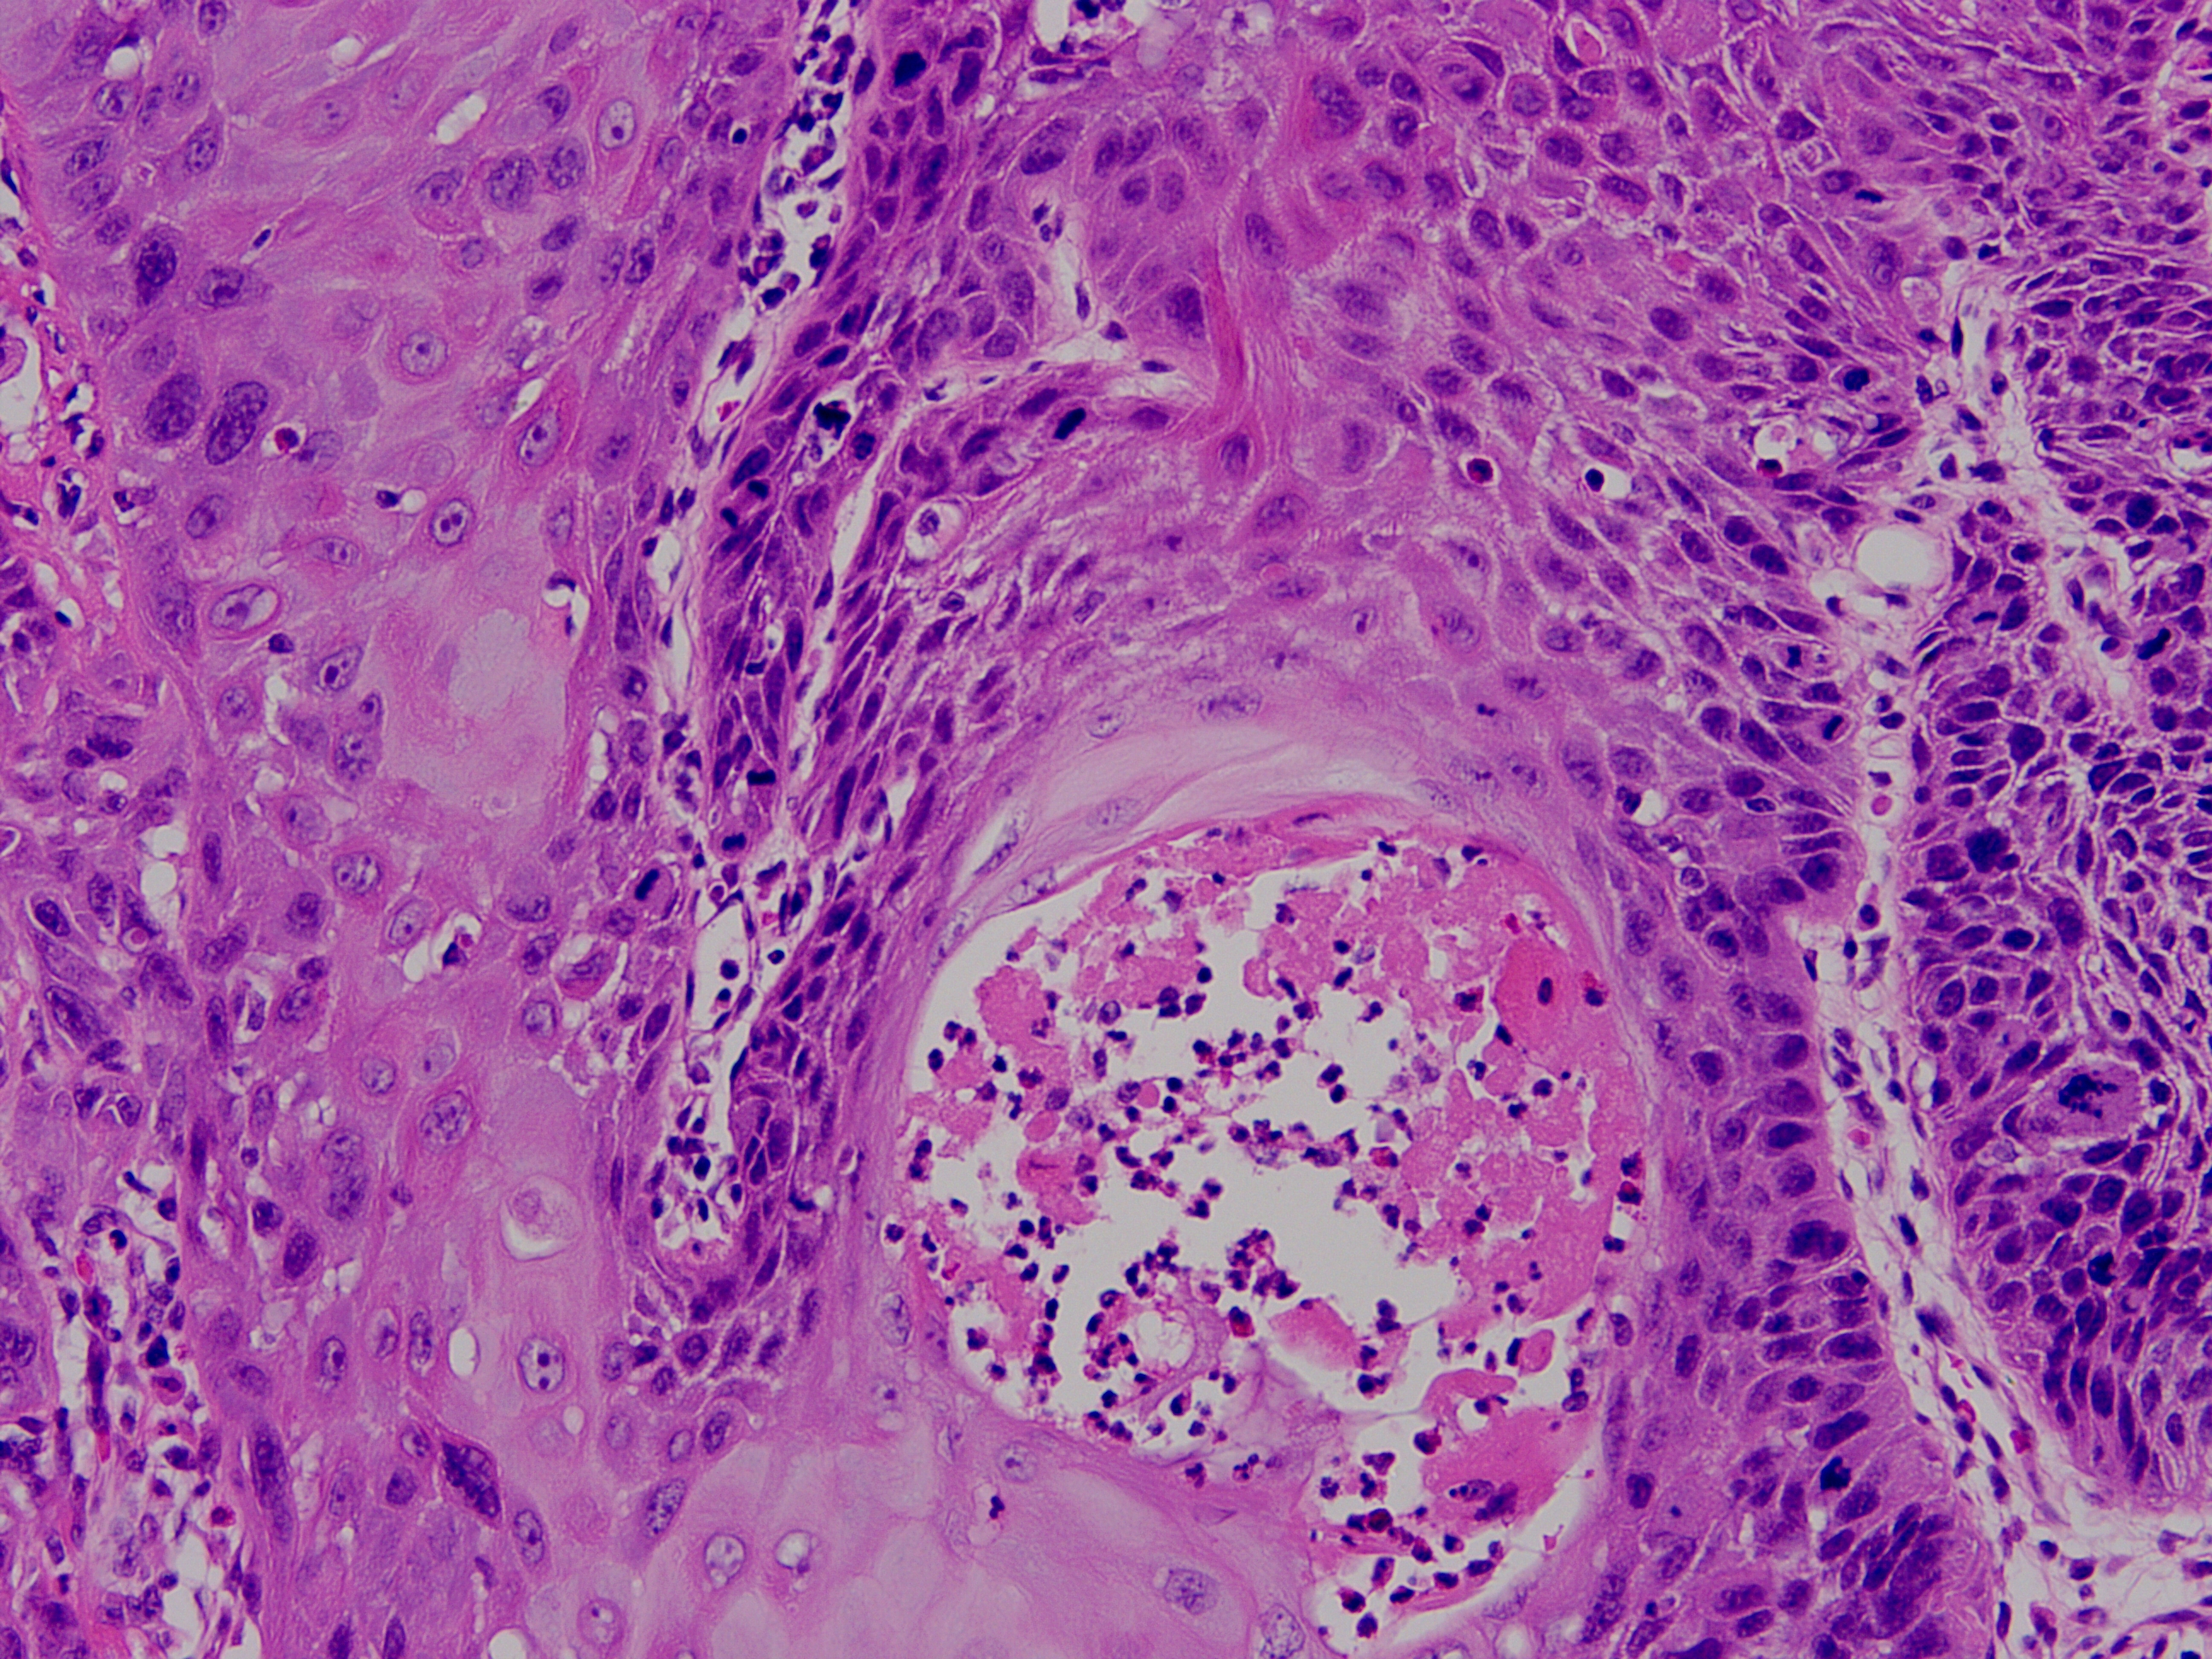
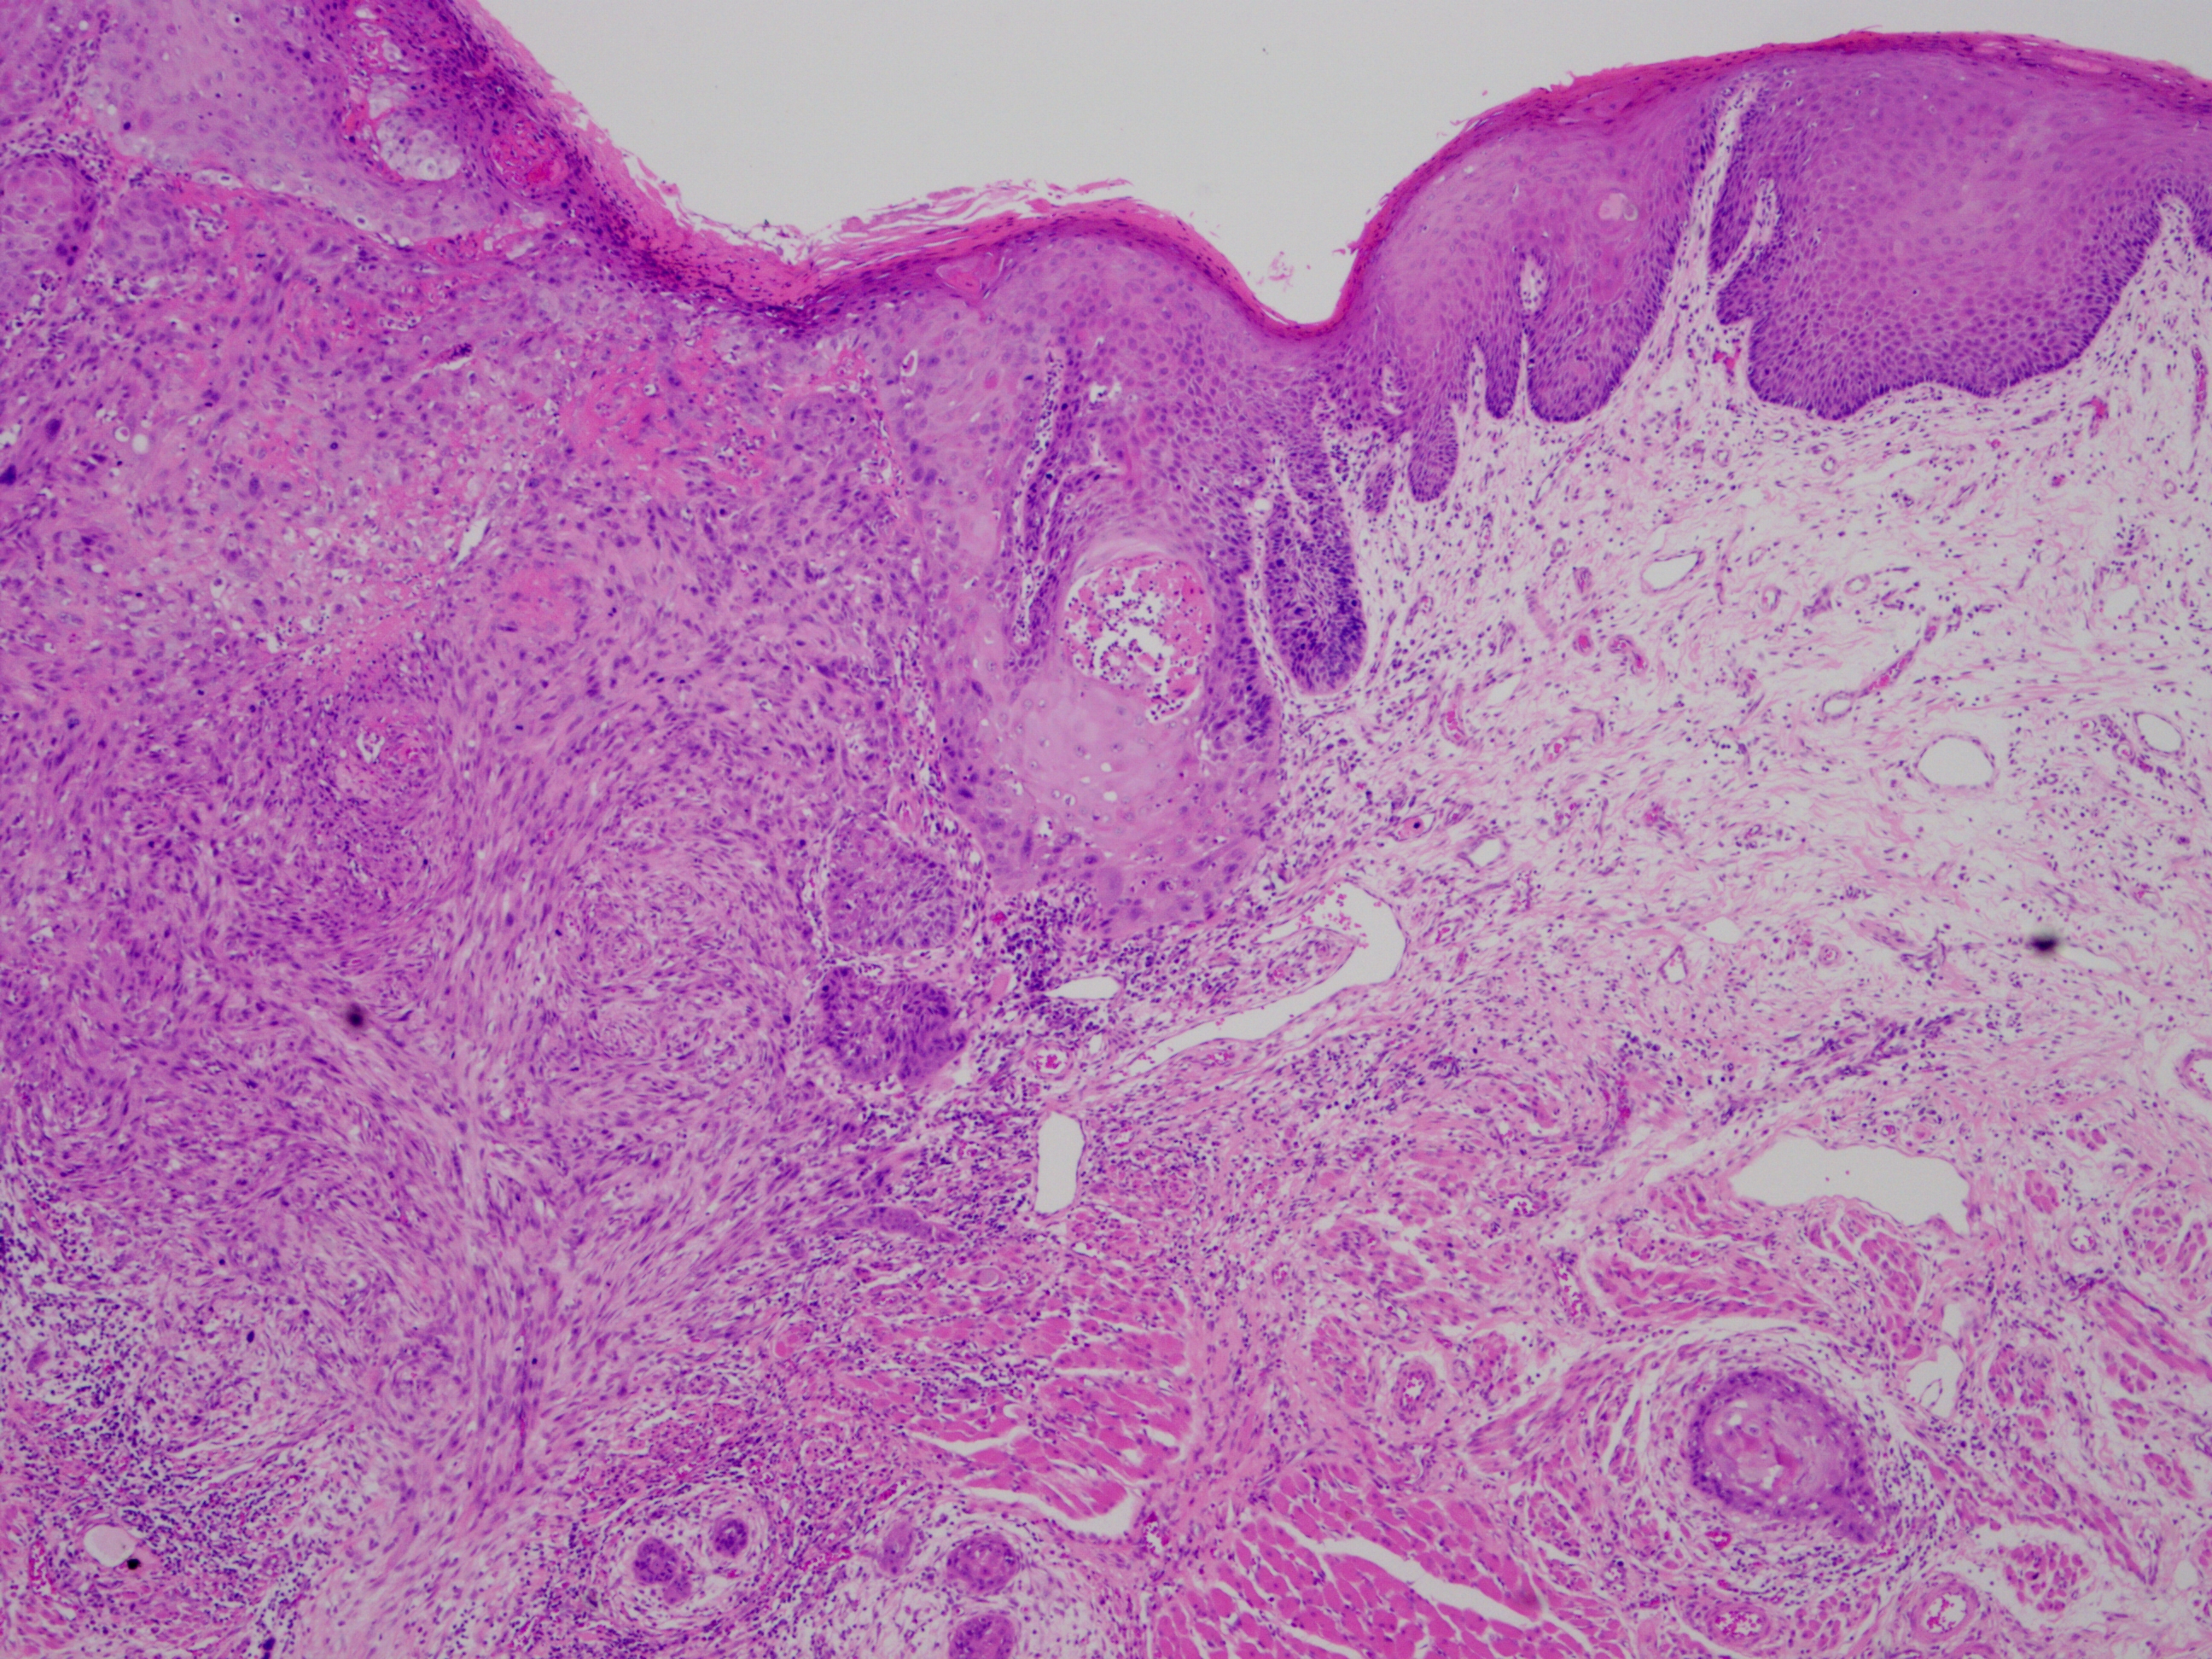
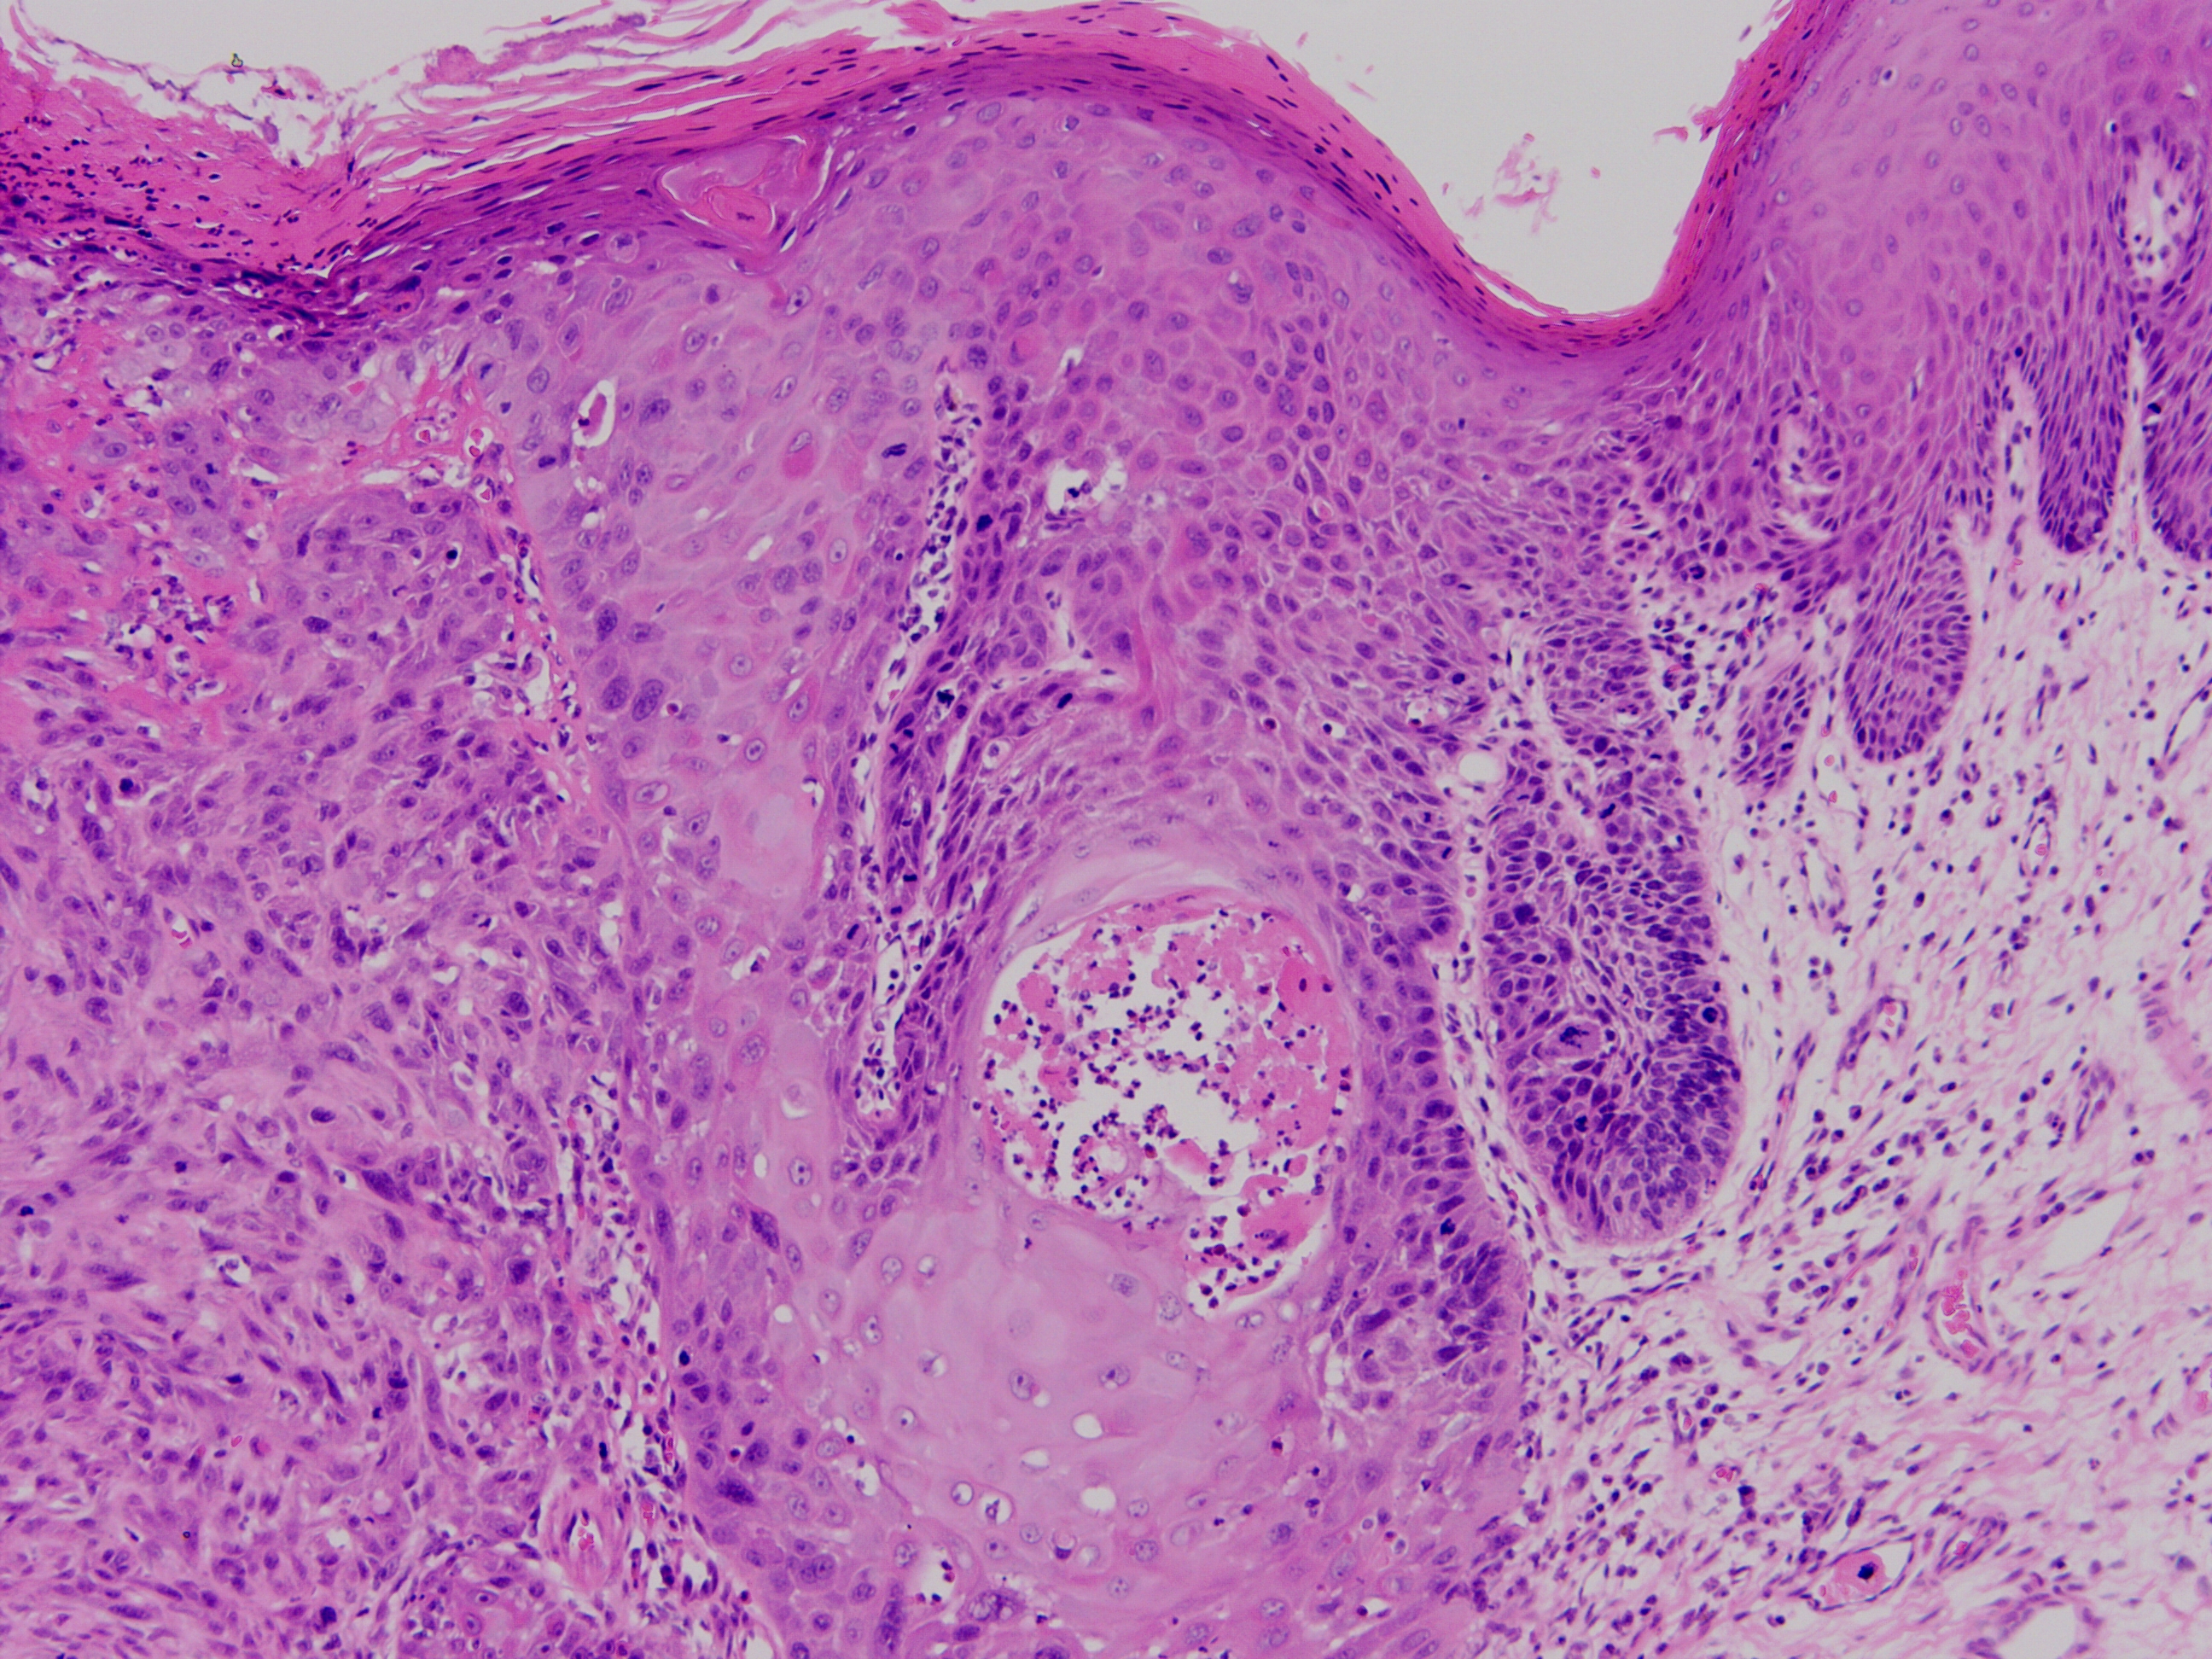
H&E-stained tissue from a patient who had surgery for a lesion of the tongue. The photos show the lesion at total magnifications of 200×, 40× and 100×, in that order.
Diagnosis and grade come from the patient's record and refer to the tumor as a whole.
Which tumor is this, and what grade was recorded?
Oral squamous cell carcinoma, poorly differentiated.